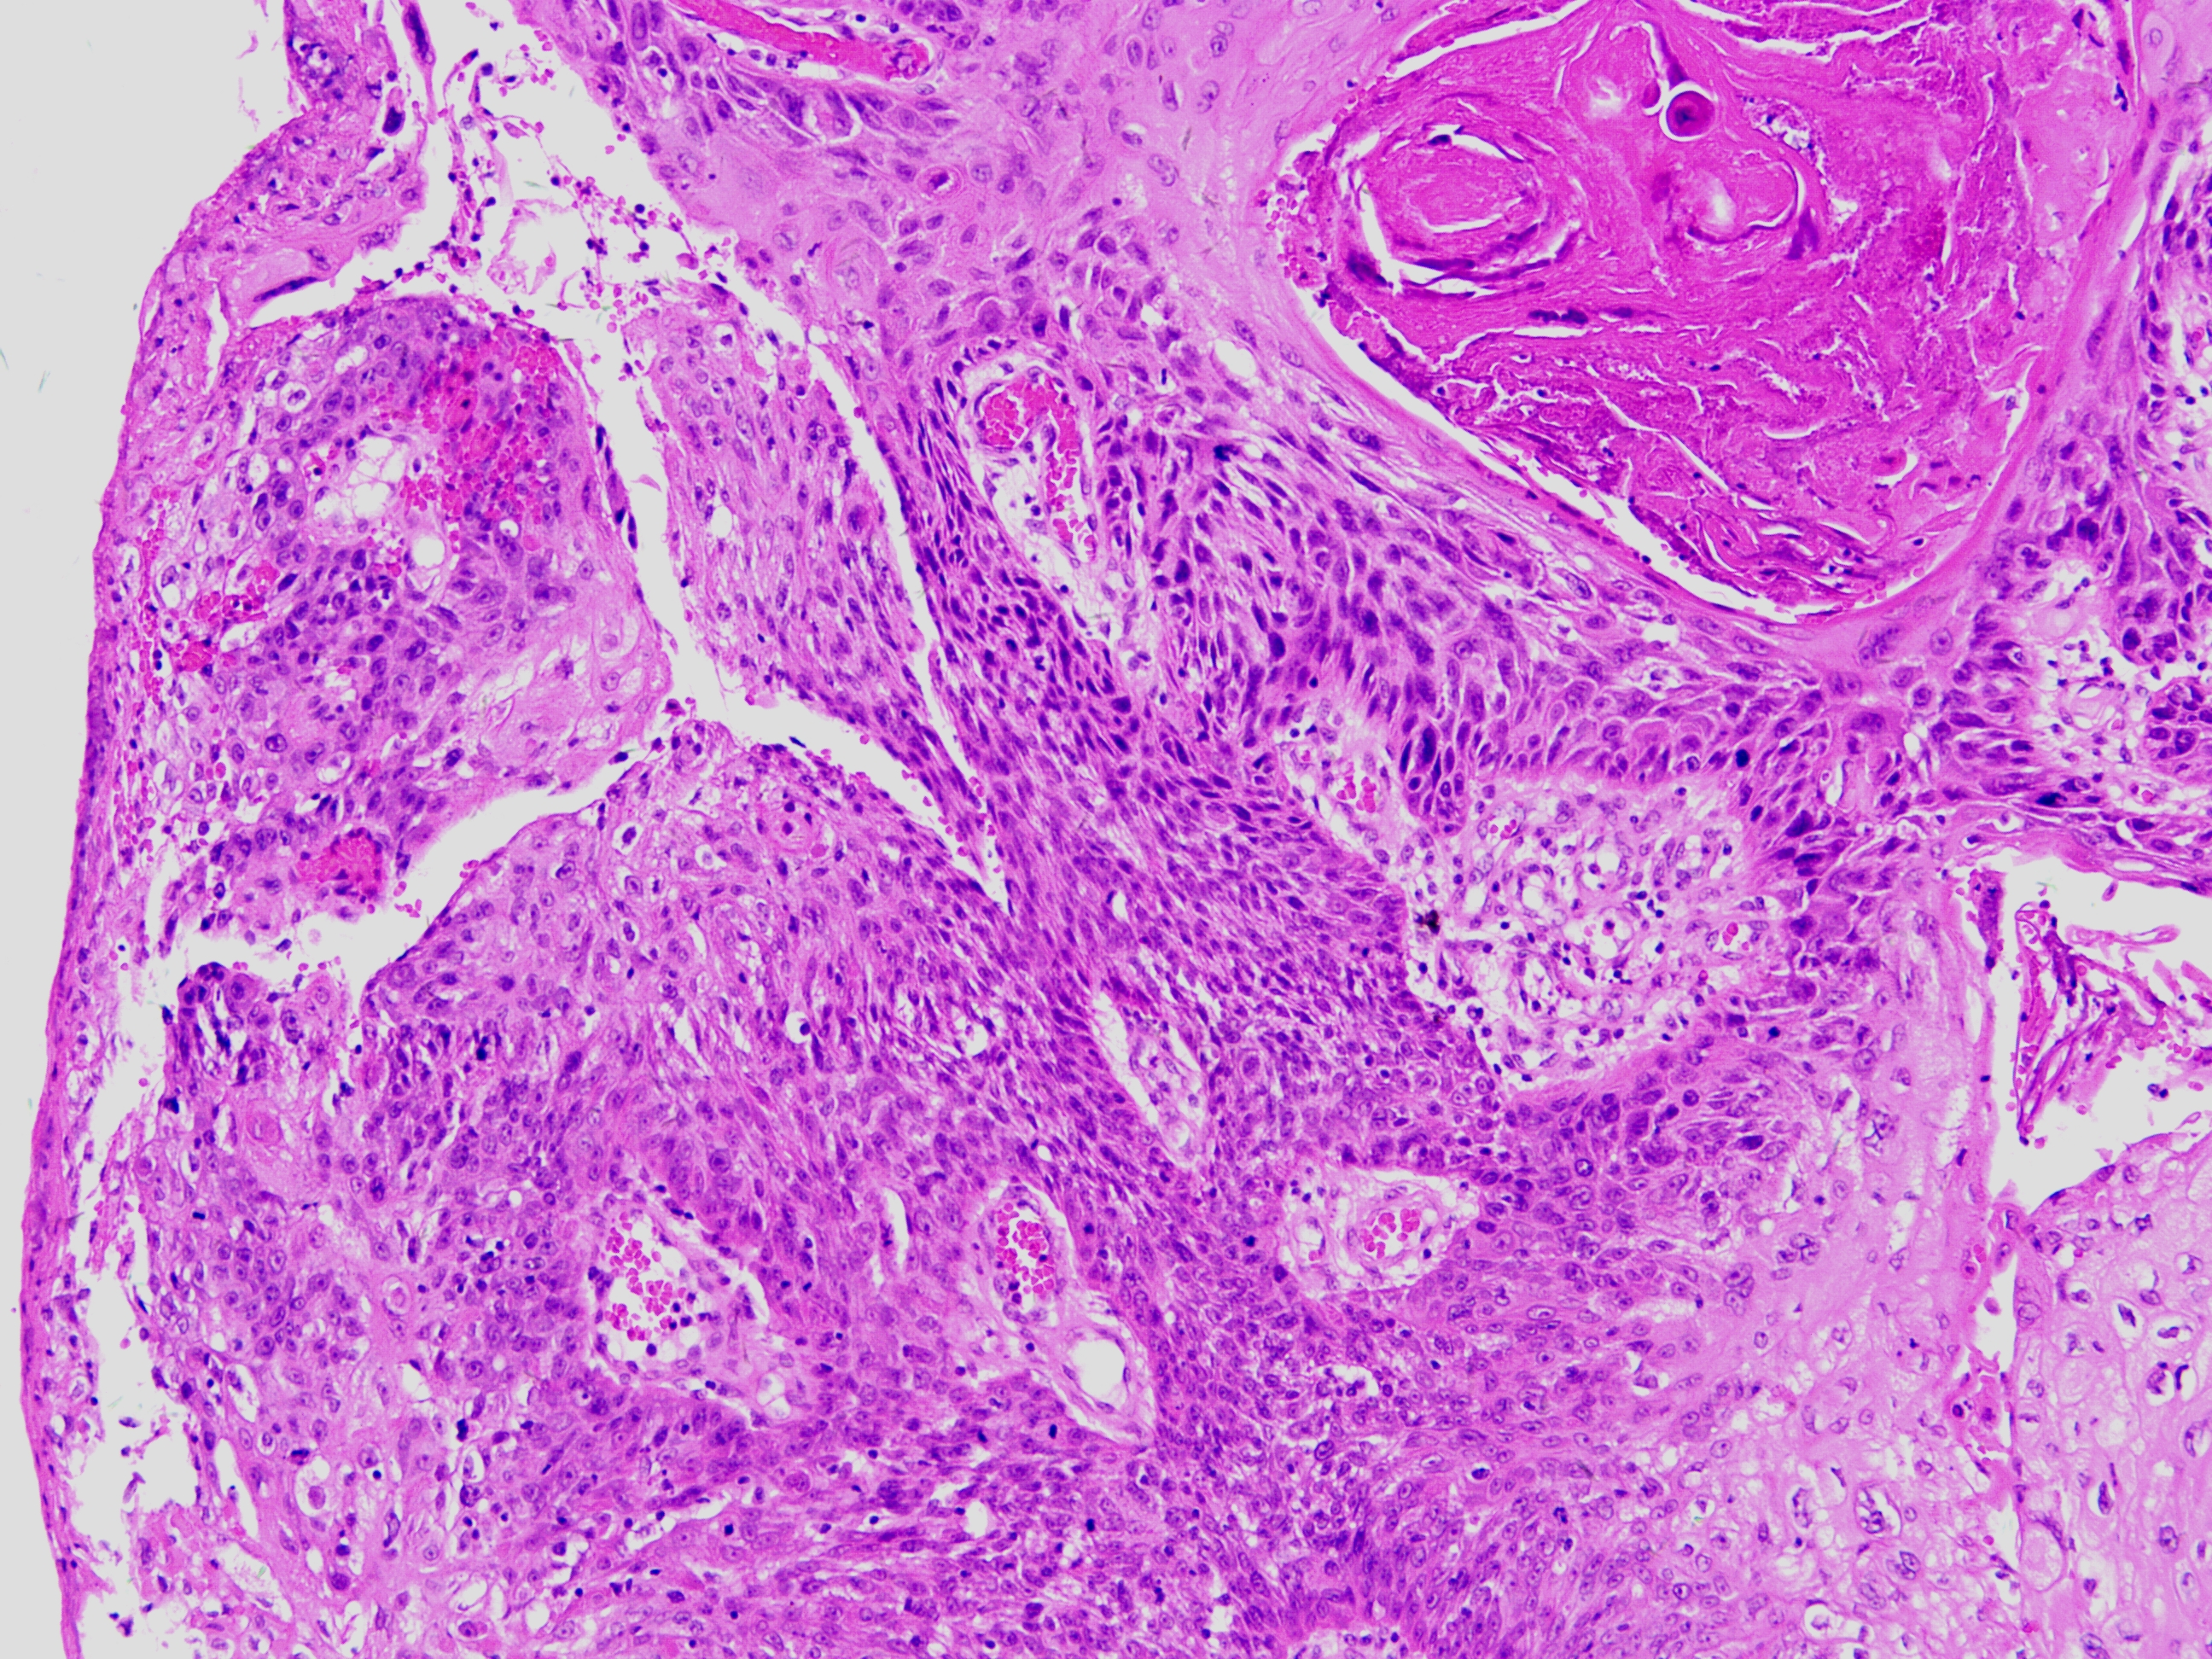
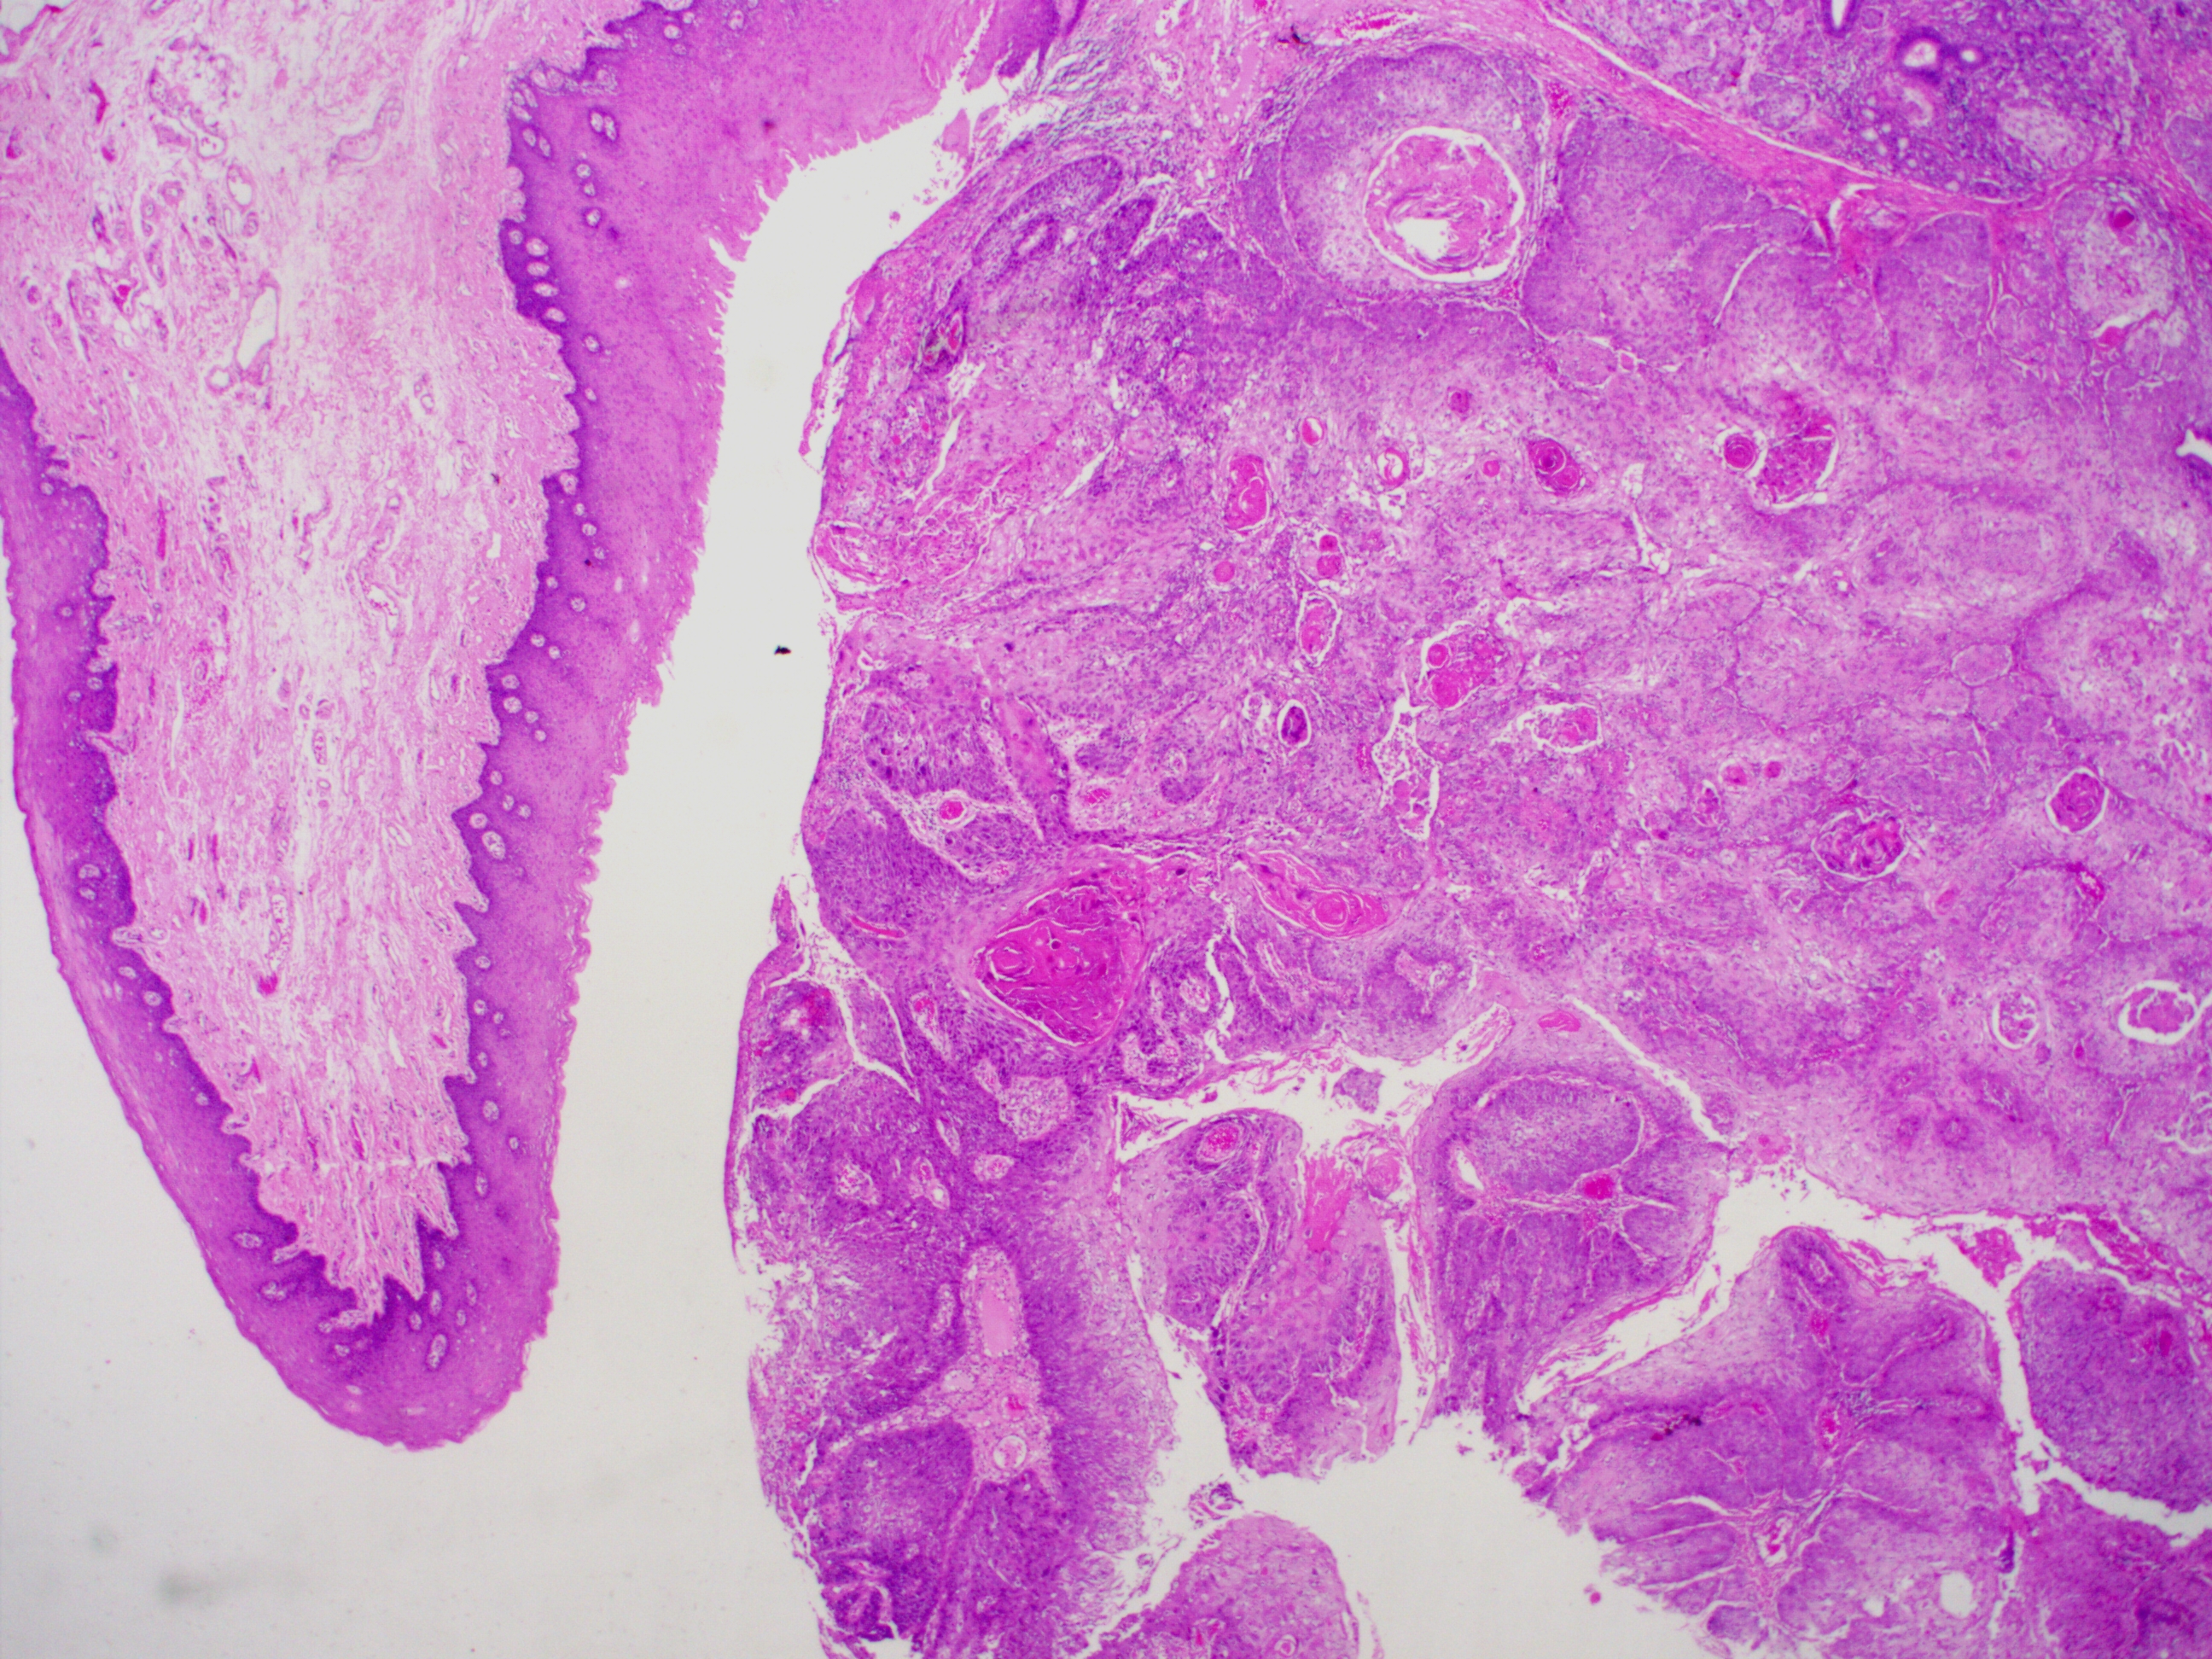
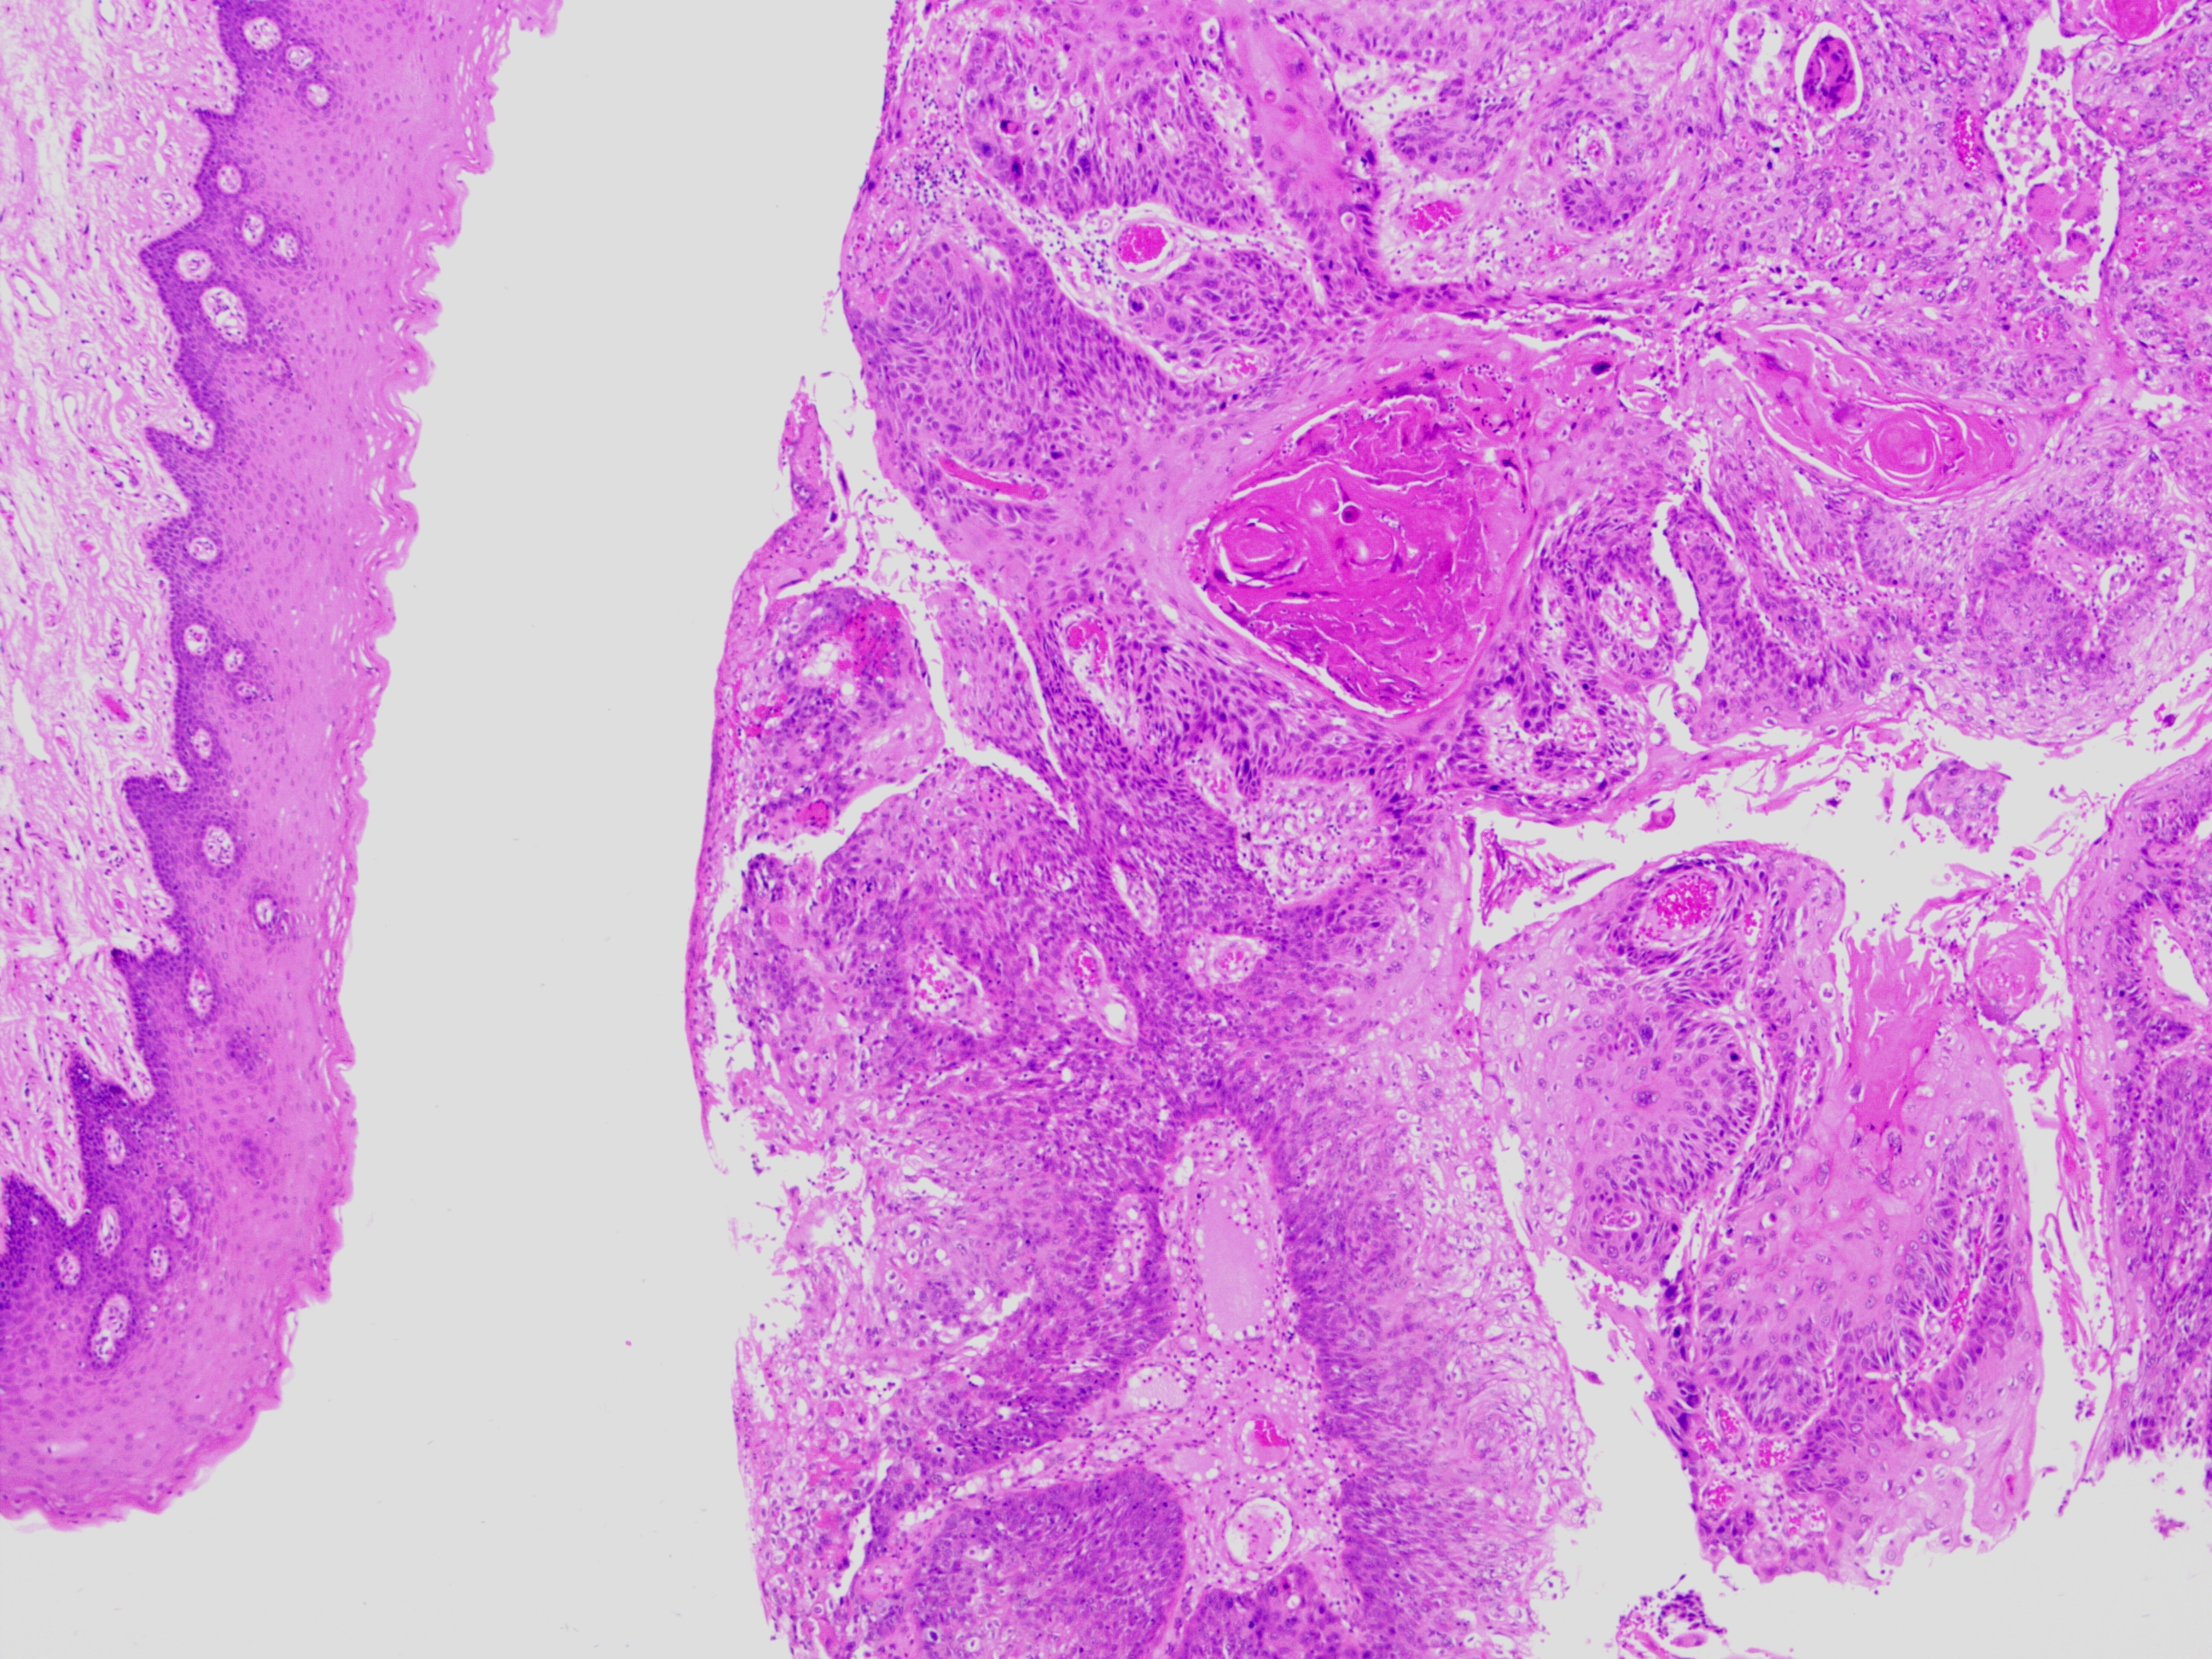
Formalin-fixed, paraffin-embedded tissue from the tongue, stained with H&E; three microscope photos from the lesion at total magnifications of 100×, 20× and 40×, in that order.
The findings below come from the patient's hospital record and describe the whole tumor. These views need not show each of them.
The tumor was diagnosed as moderately differentiated squamous cell carcinoma (G2). The record also documents intravascular tumor emboli and lymph node metastasis. The record does not list perineural invasion. The resection margin was recorded as clear of tumor.